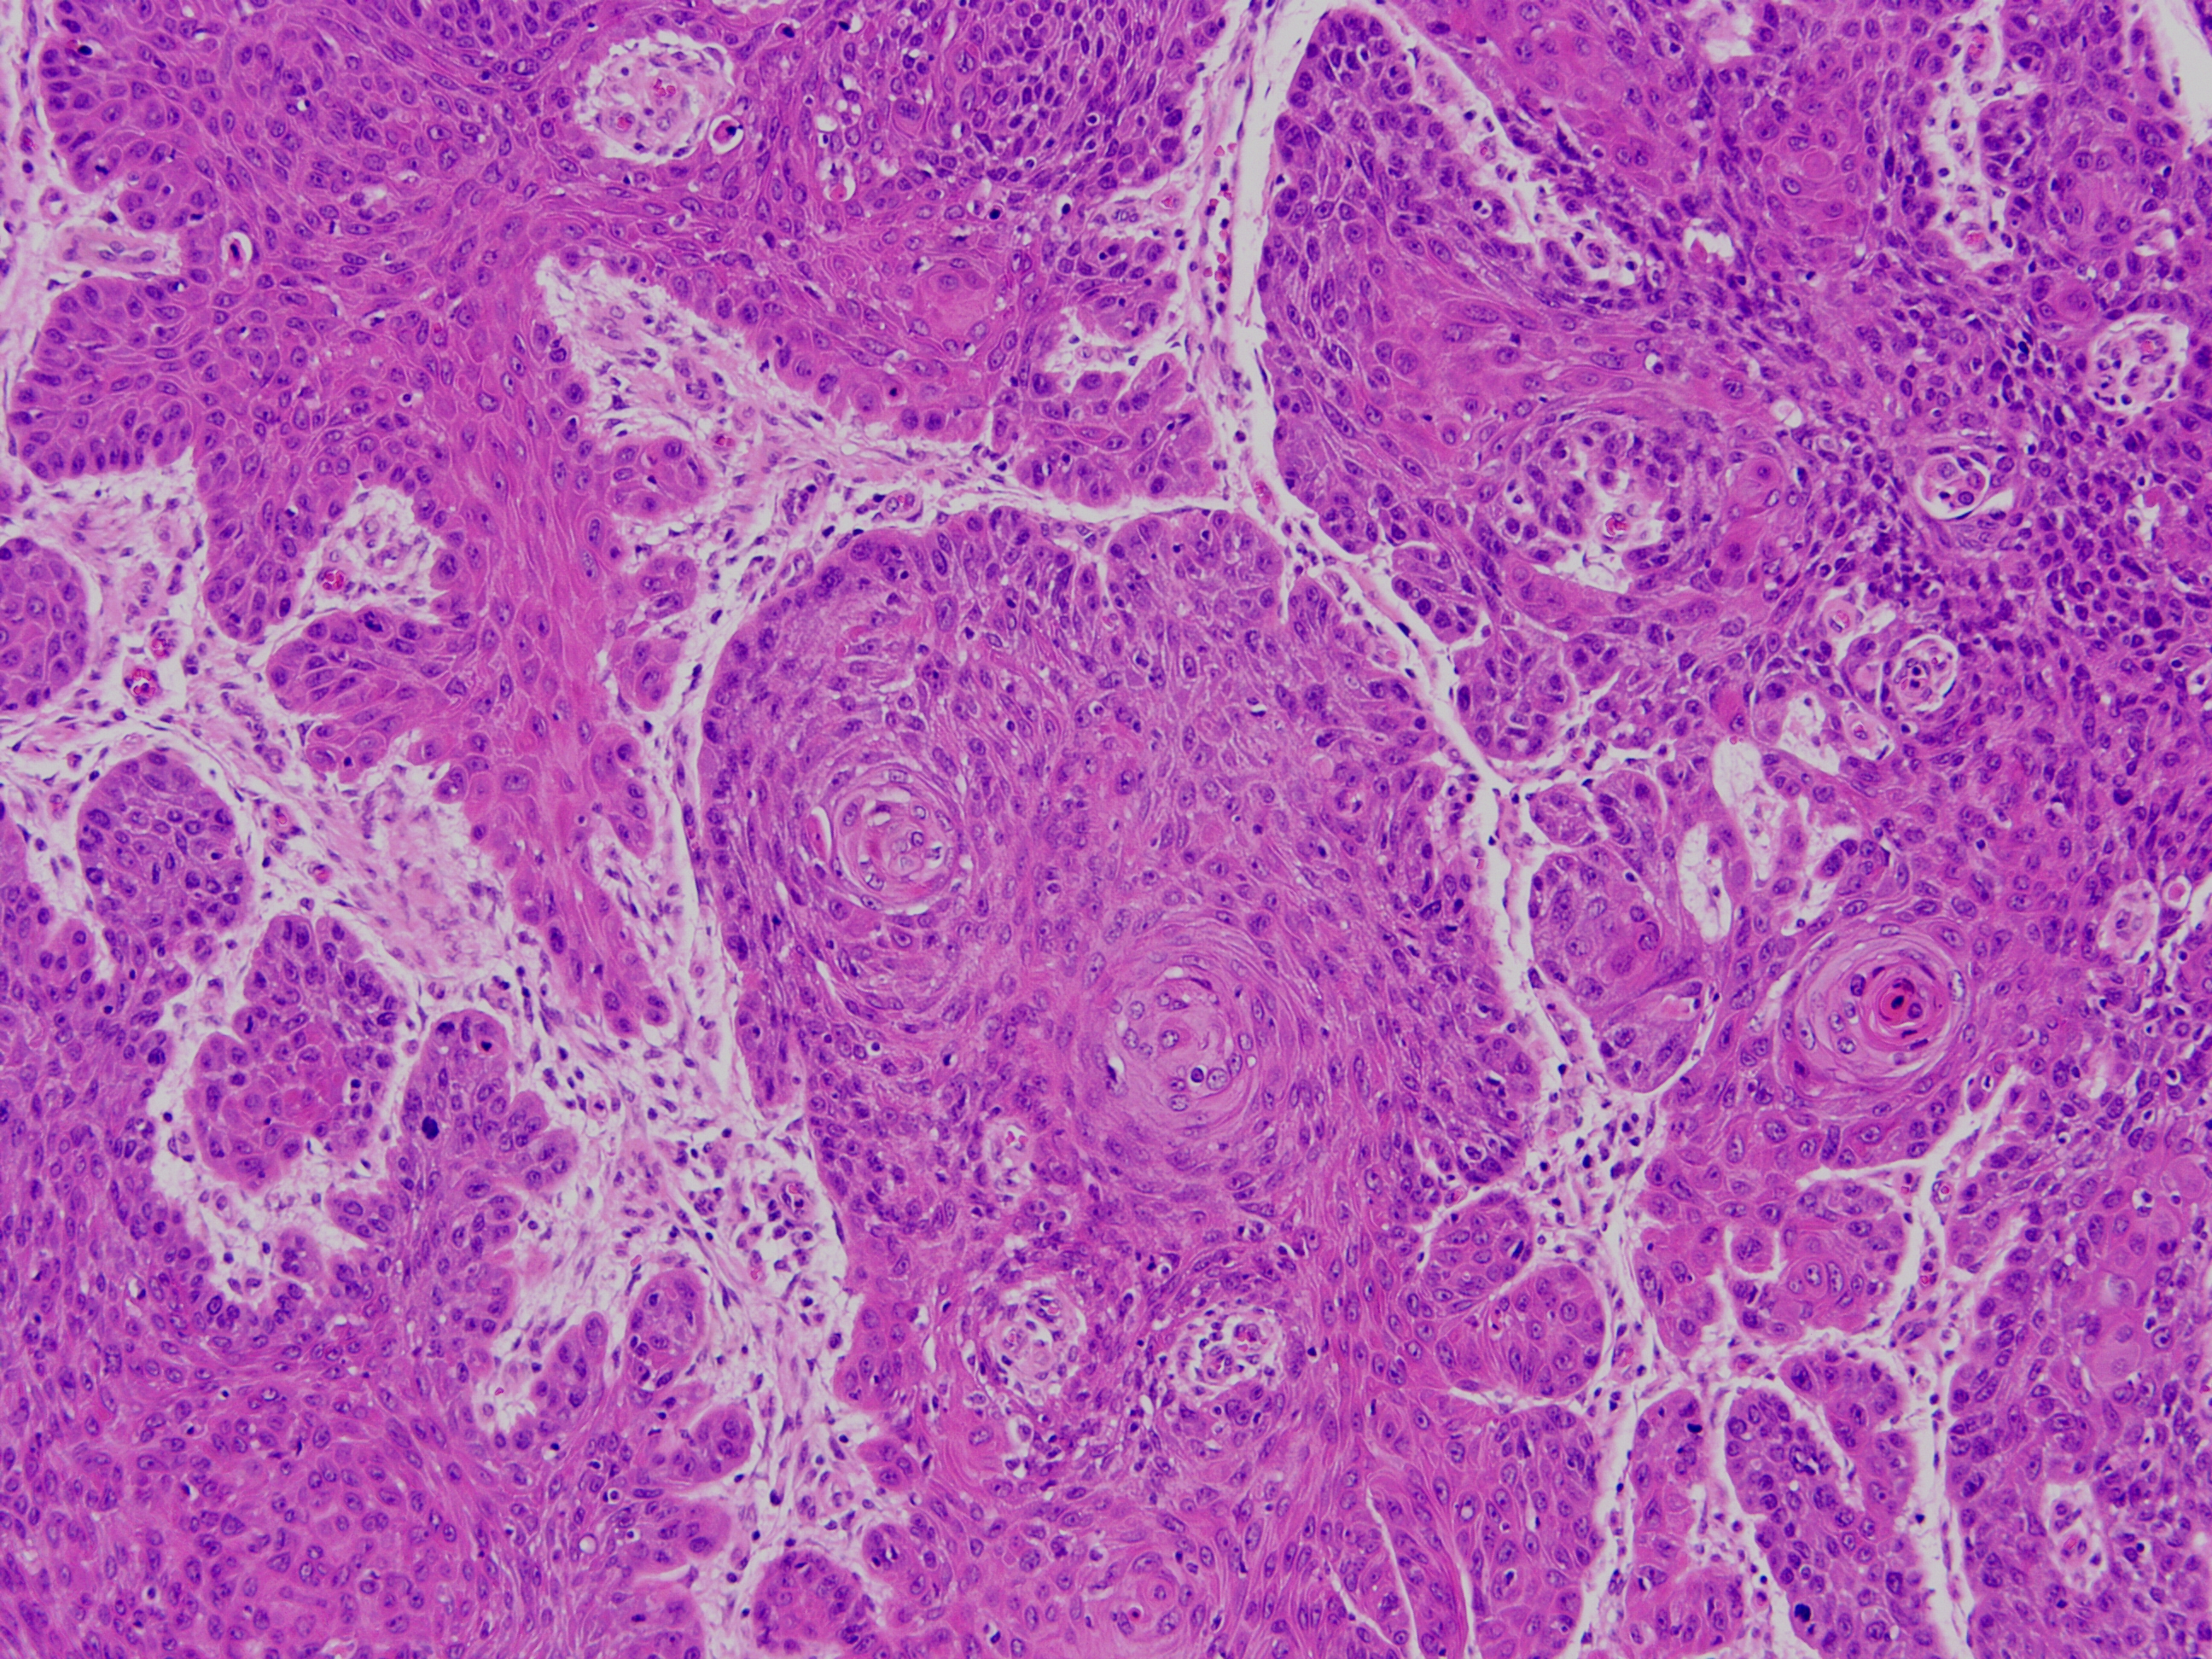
Figure 1. H&E, original magnification ×100.
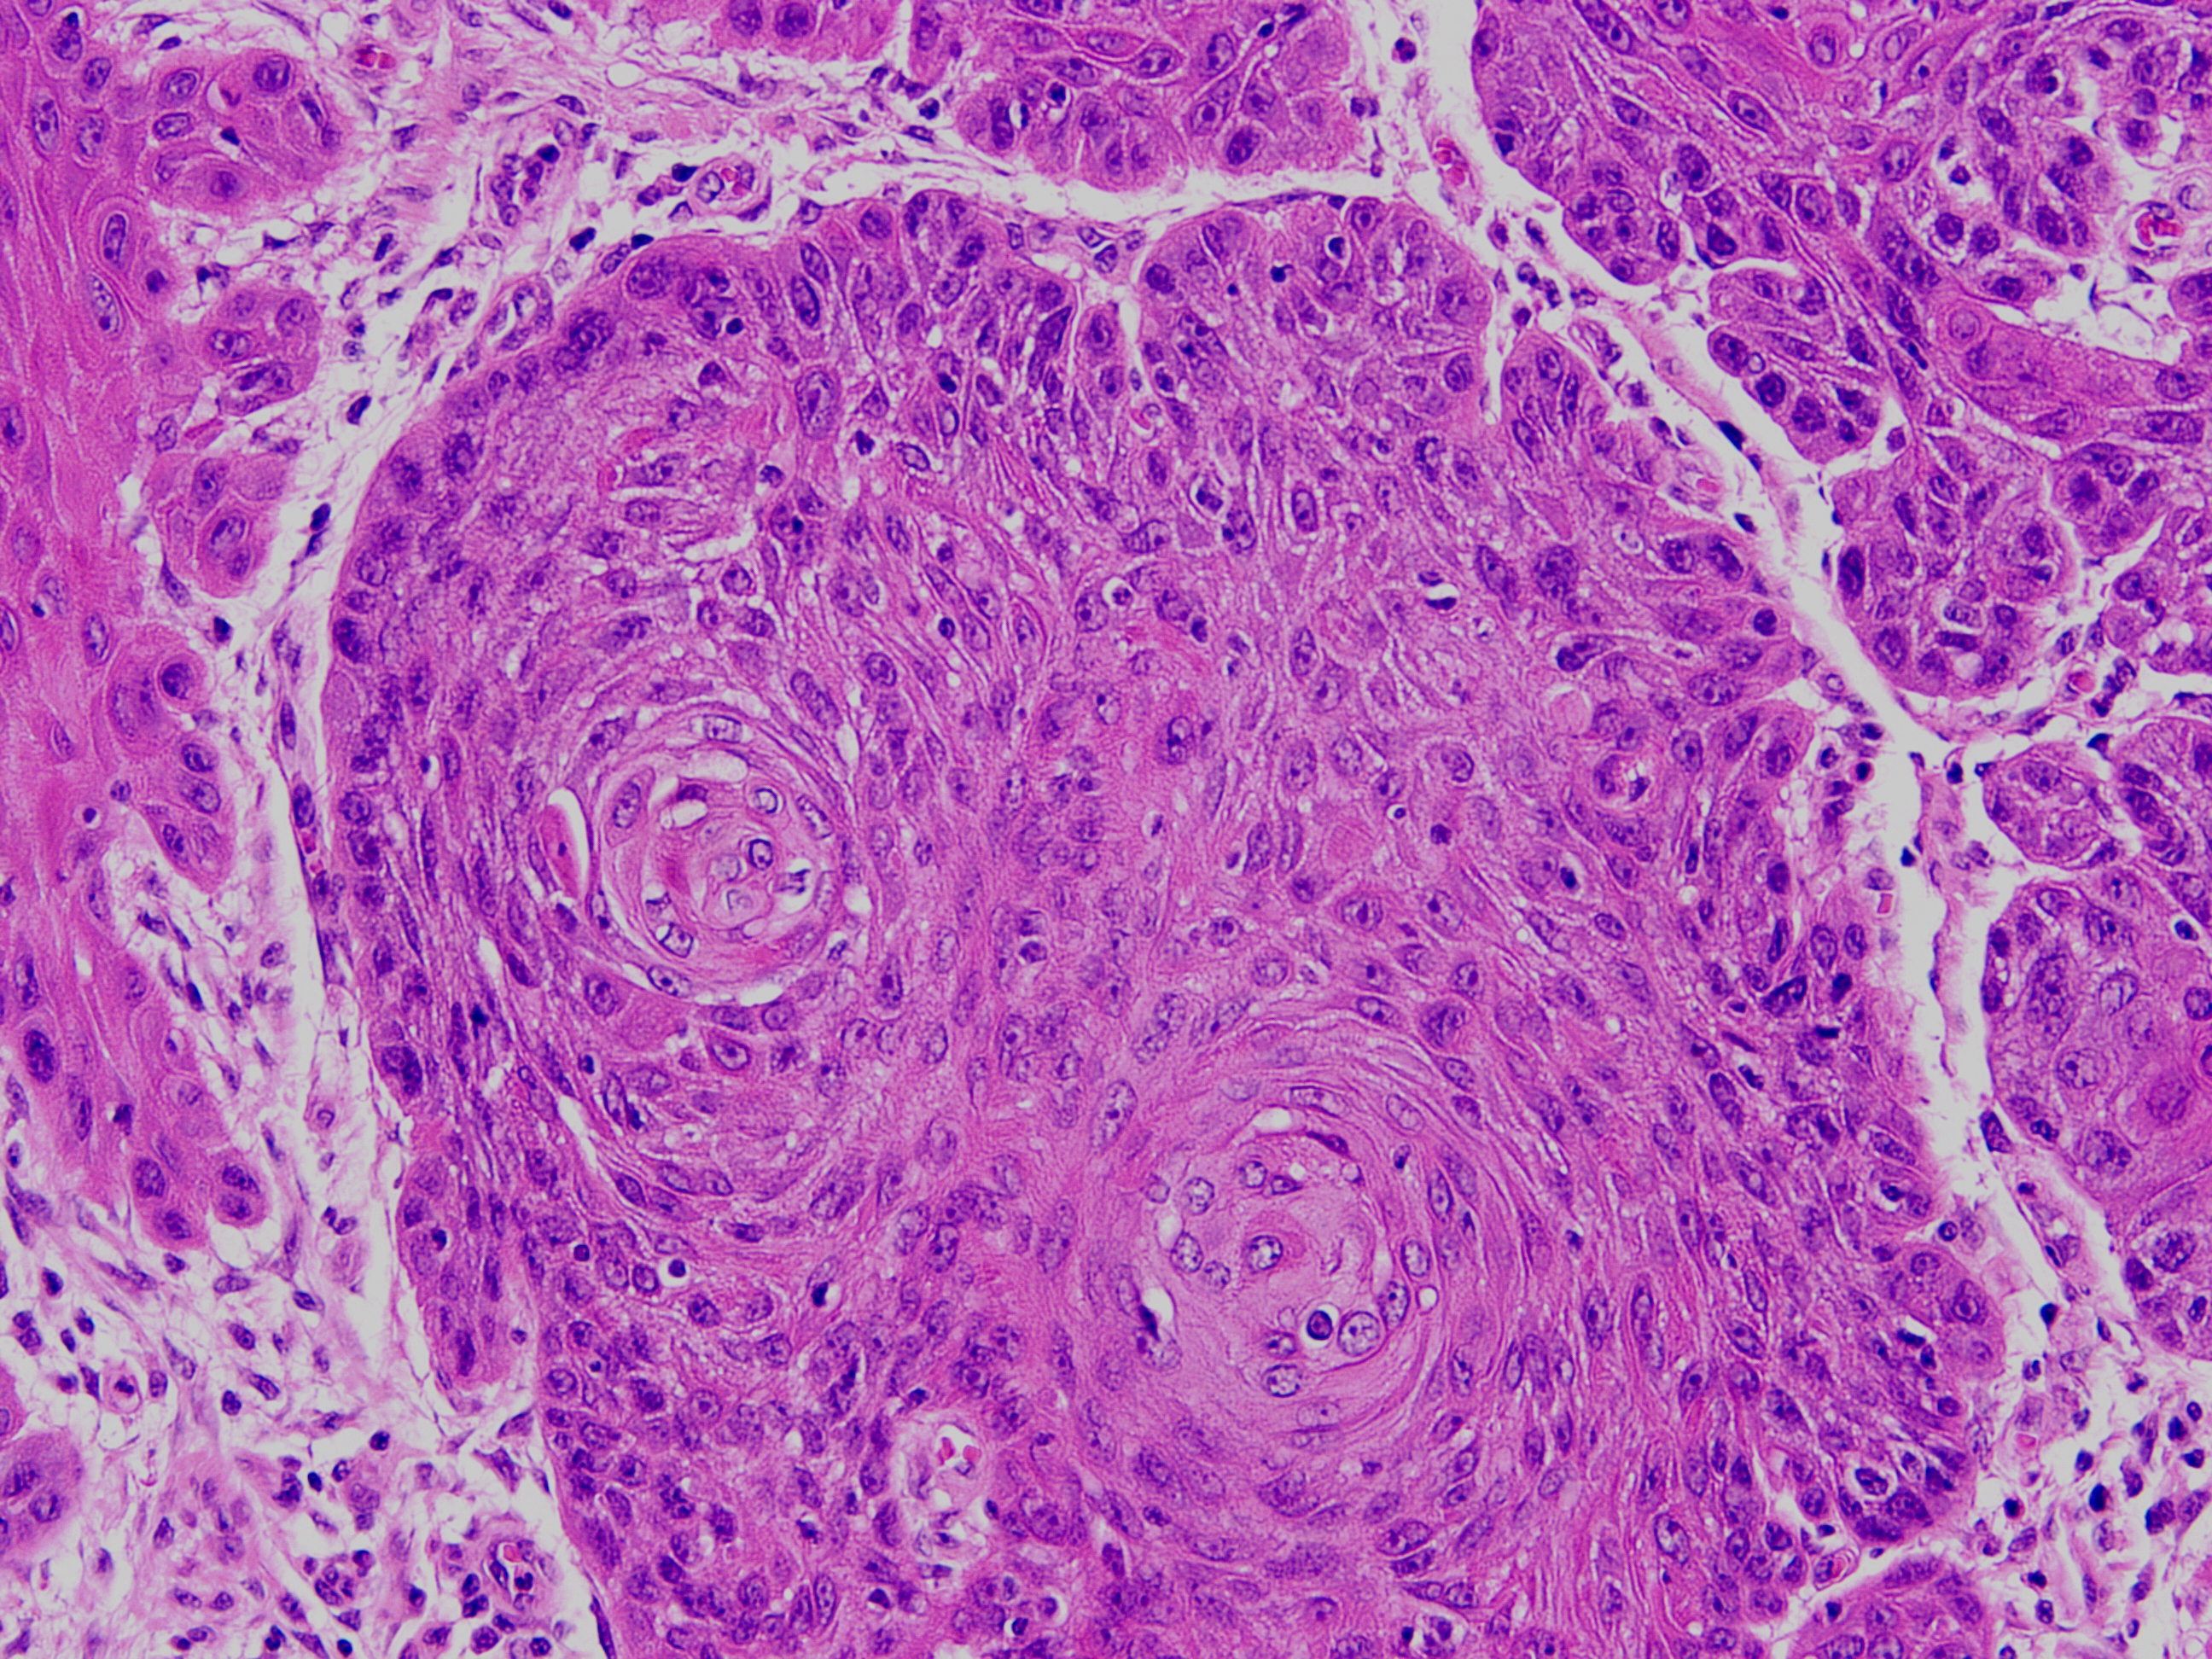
Figure 2. H&E, original magnification ×200.
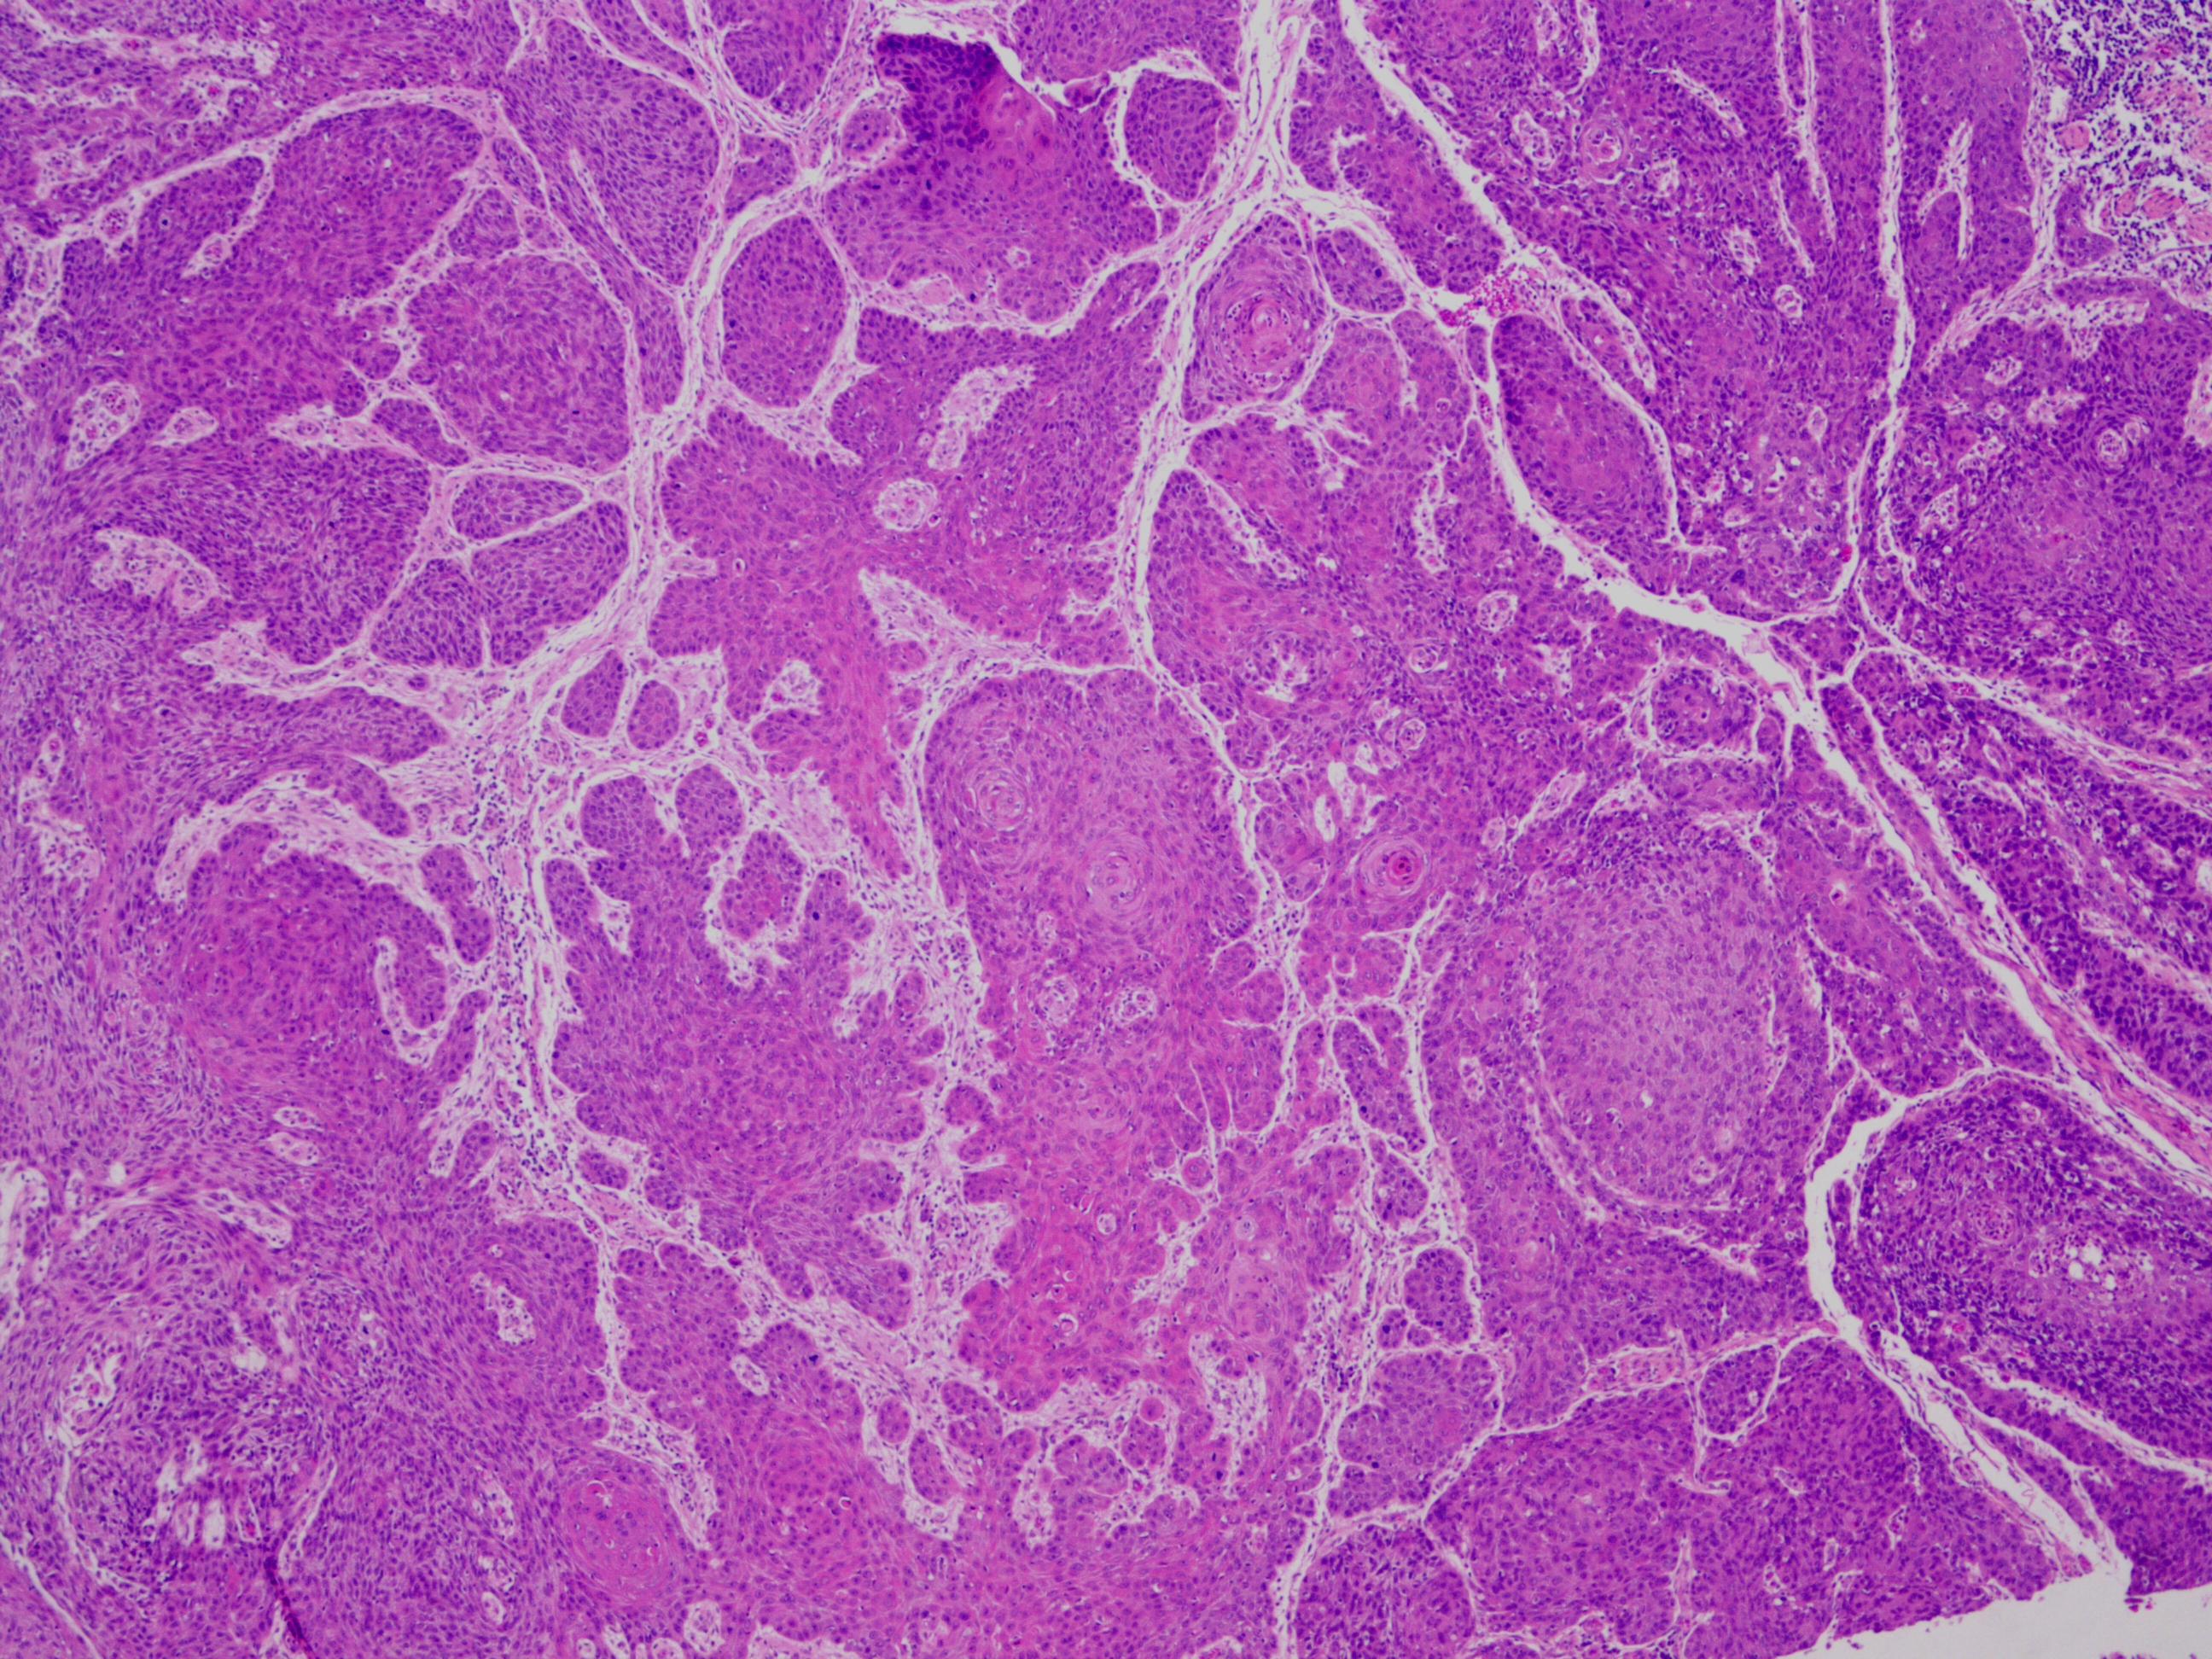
Figure 3. H&E, original magnification ×40.
Histology of a lesion of the gingiva or jaw (H&E). The pathologist photographed the center of the lesion.
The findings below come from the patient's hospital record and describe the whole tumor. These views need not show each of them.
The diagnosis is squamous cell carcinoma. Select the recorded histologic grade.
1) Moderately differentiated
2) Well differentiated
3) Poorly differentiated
Answer: 1) Moderately differentiated.
The record shows no vascular invasion, perineural invasion or regional lymph node metastasis. The record gives the surgical margin as clear of tumor.